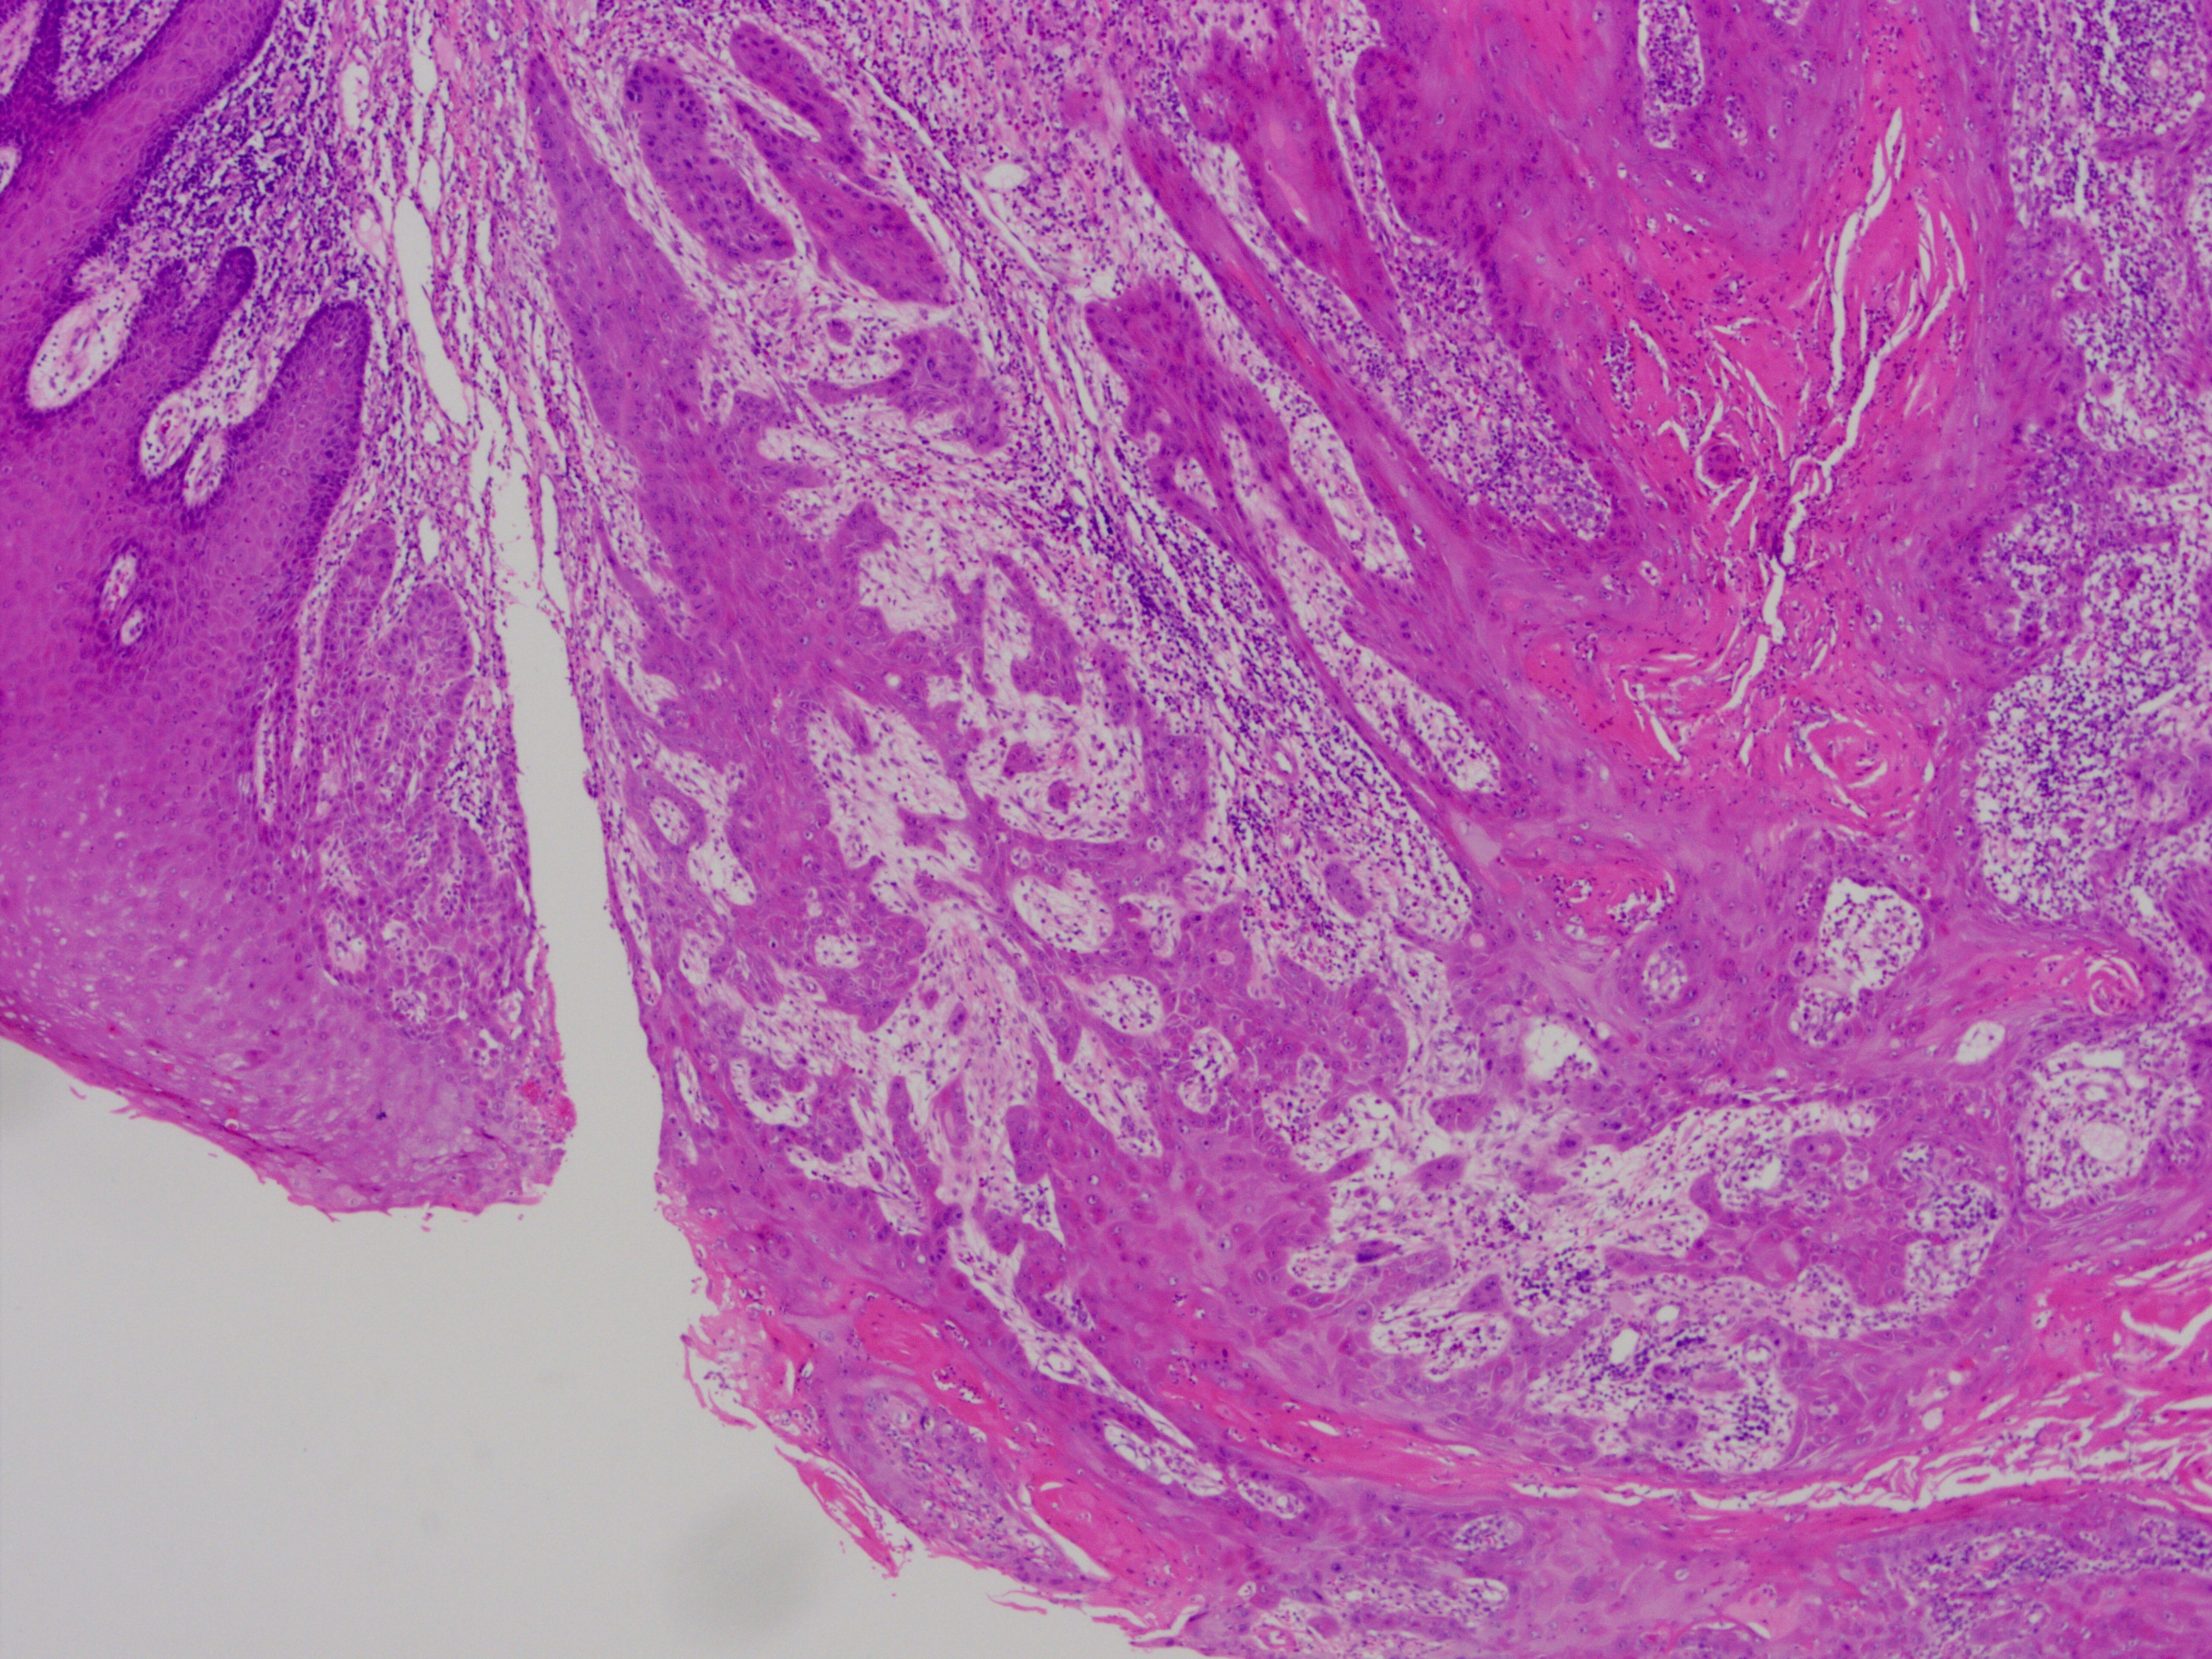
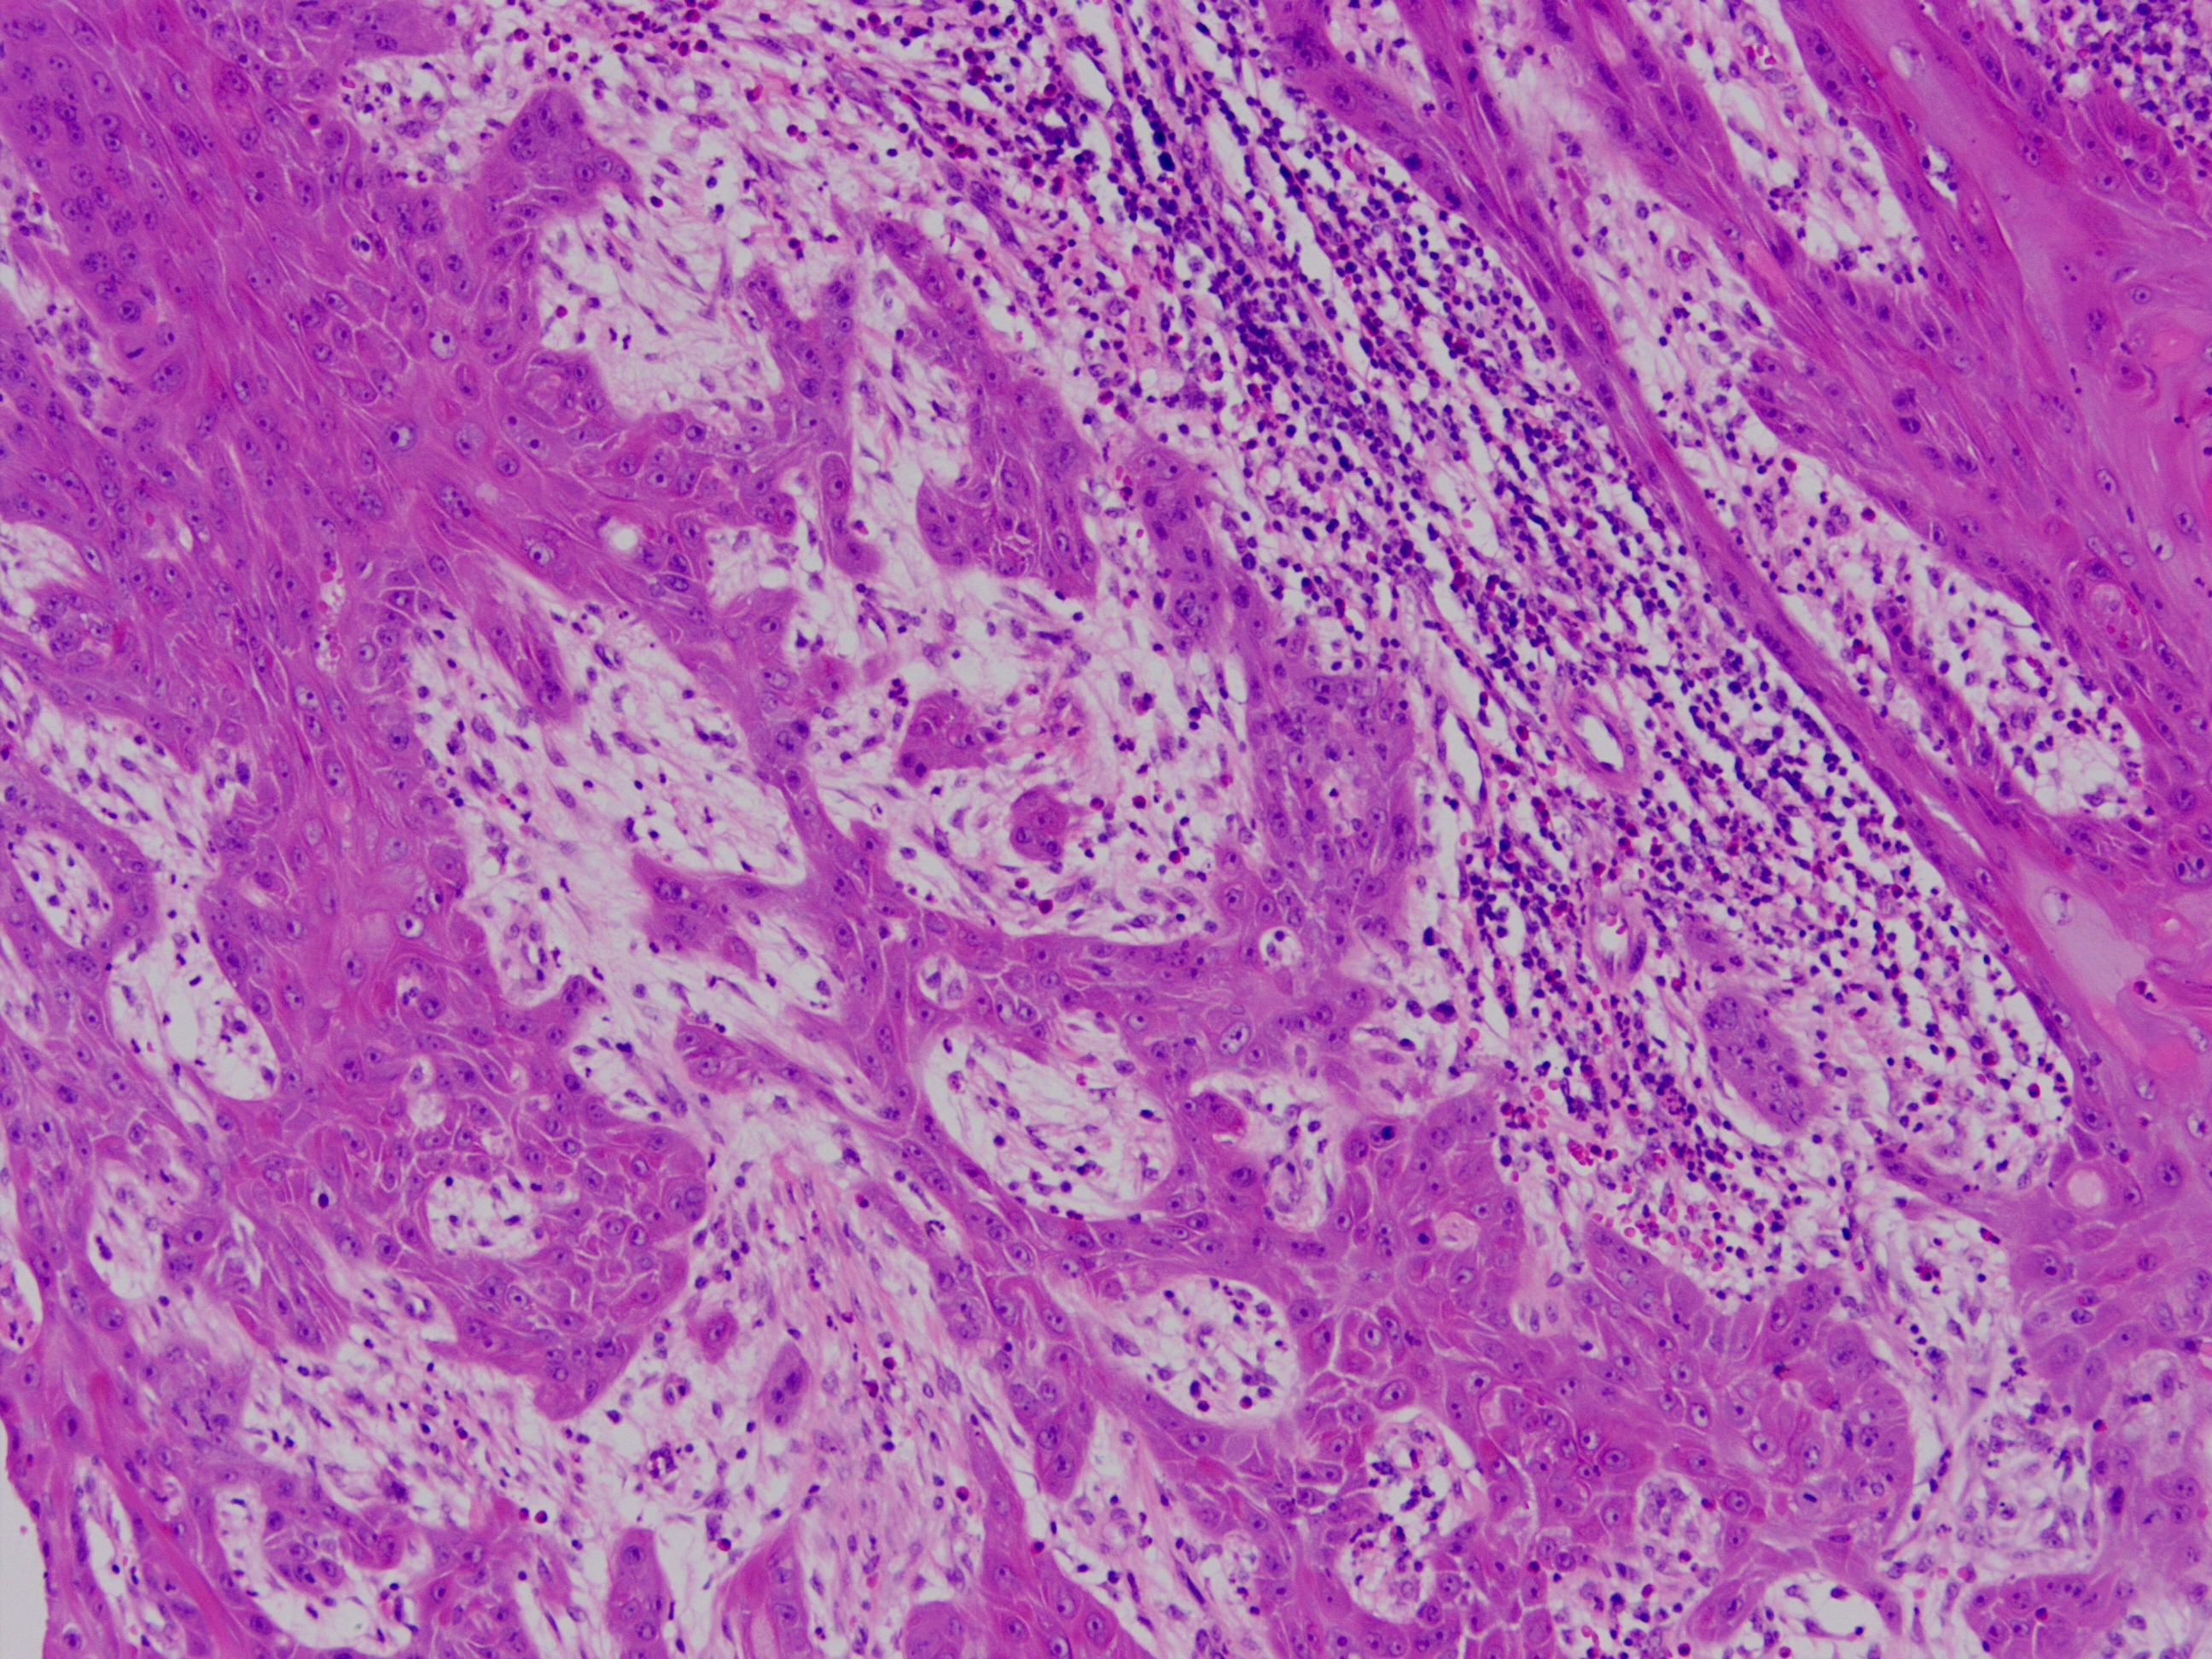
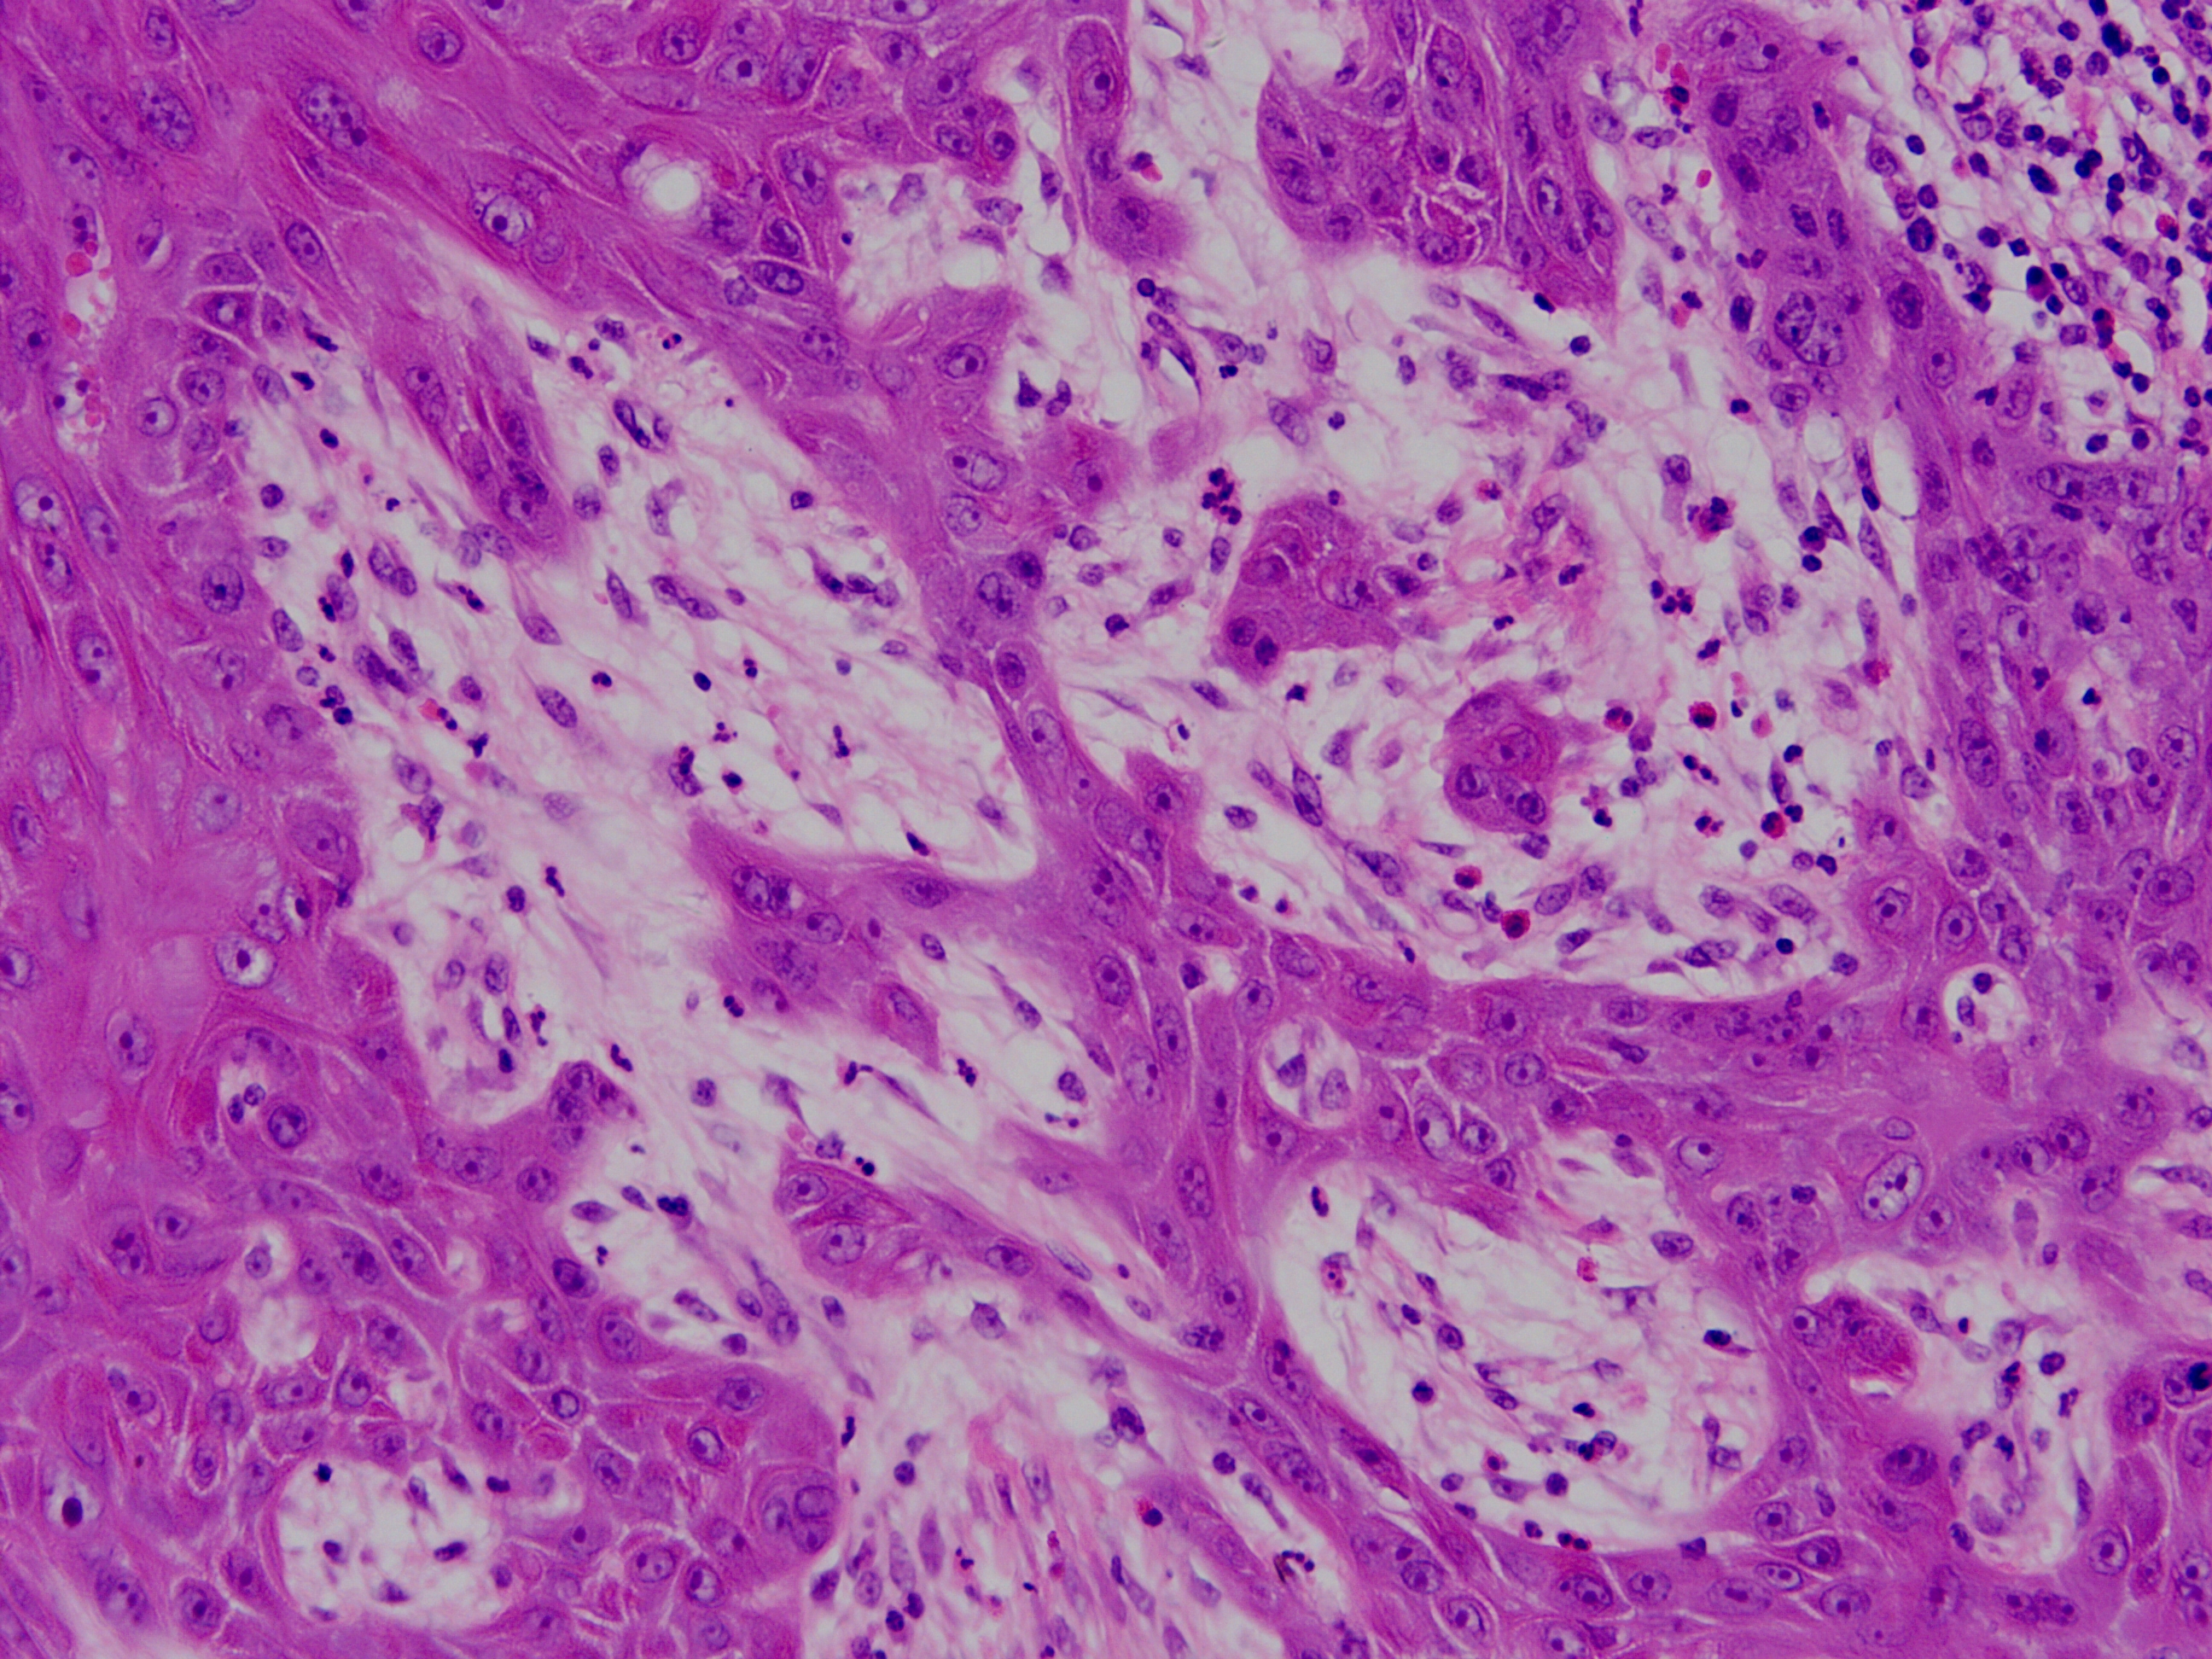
H&E section from the tongue showing the lesion with objectives of 4×, 10× and 20×, in that order.
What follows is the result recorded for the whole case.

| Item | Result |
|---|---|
| Diagnosis | oral squamous cell carcinoma |
| Differentiation | moderately differentiated |